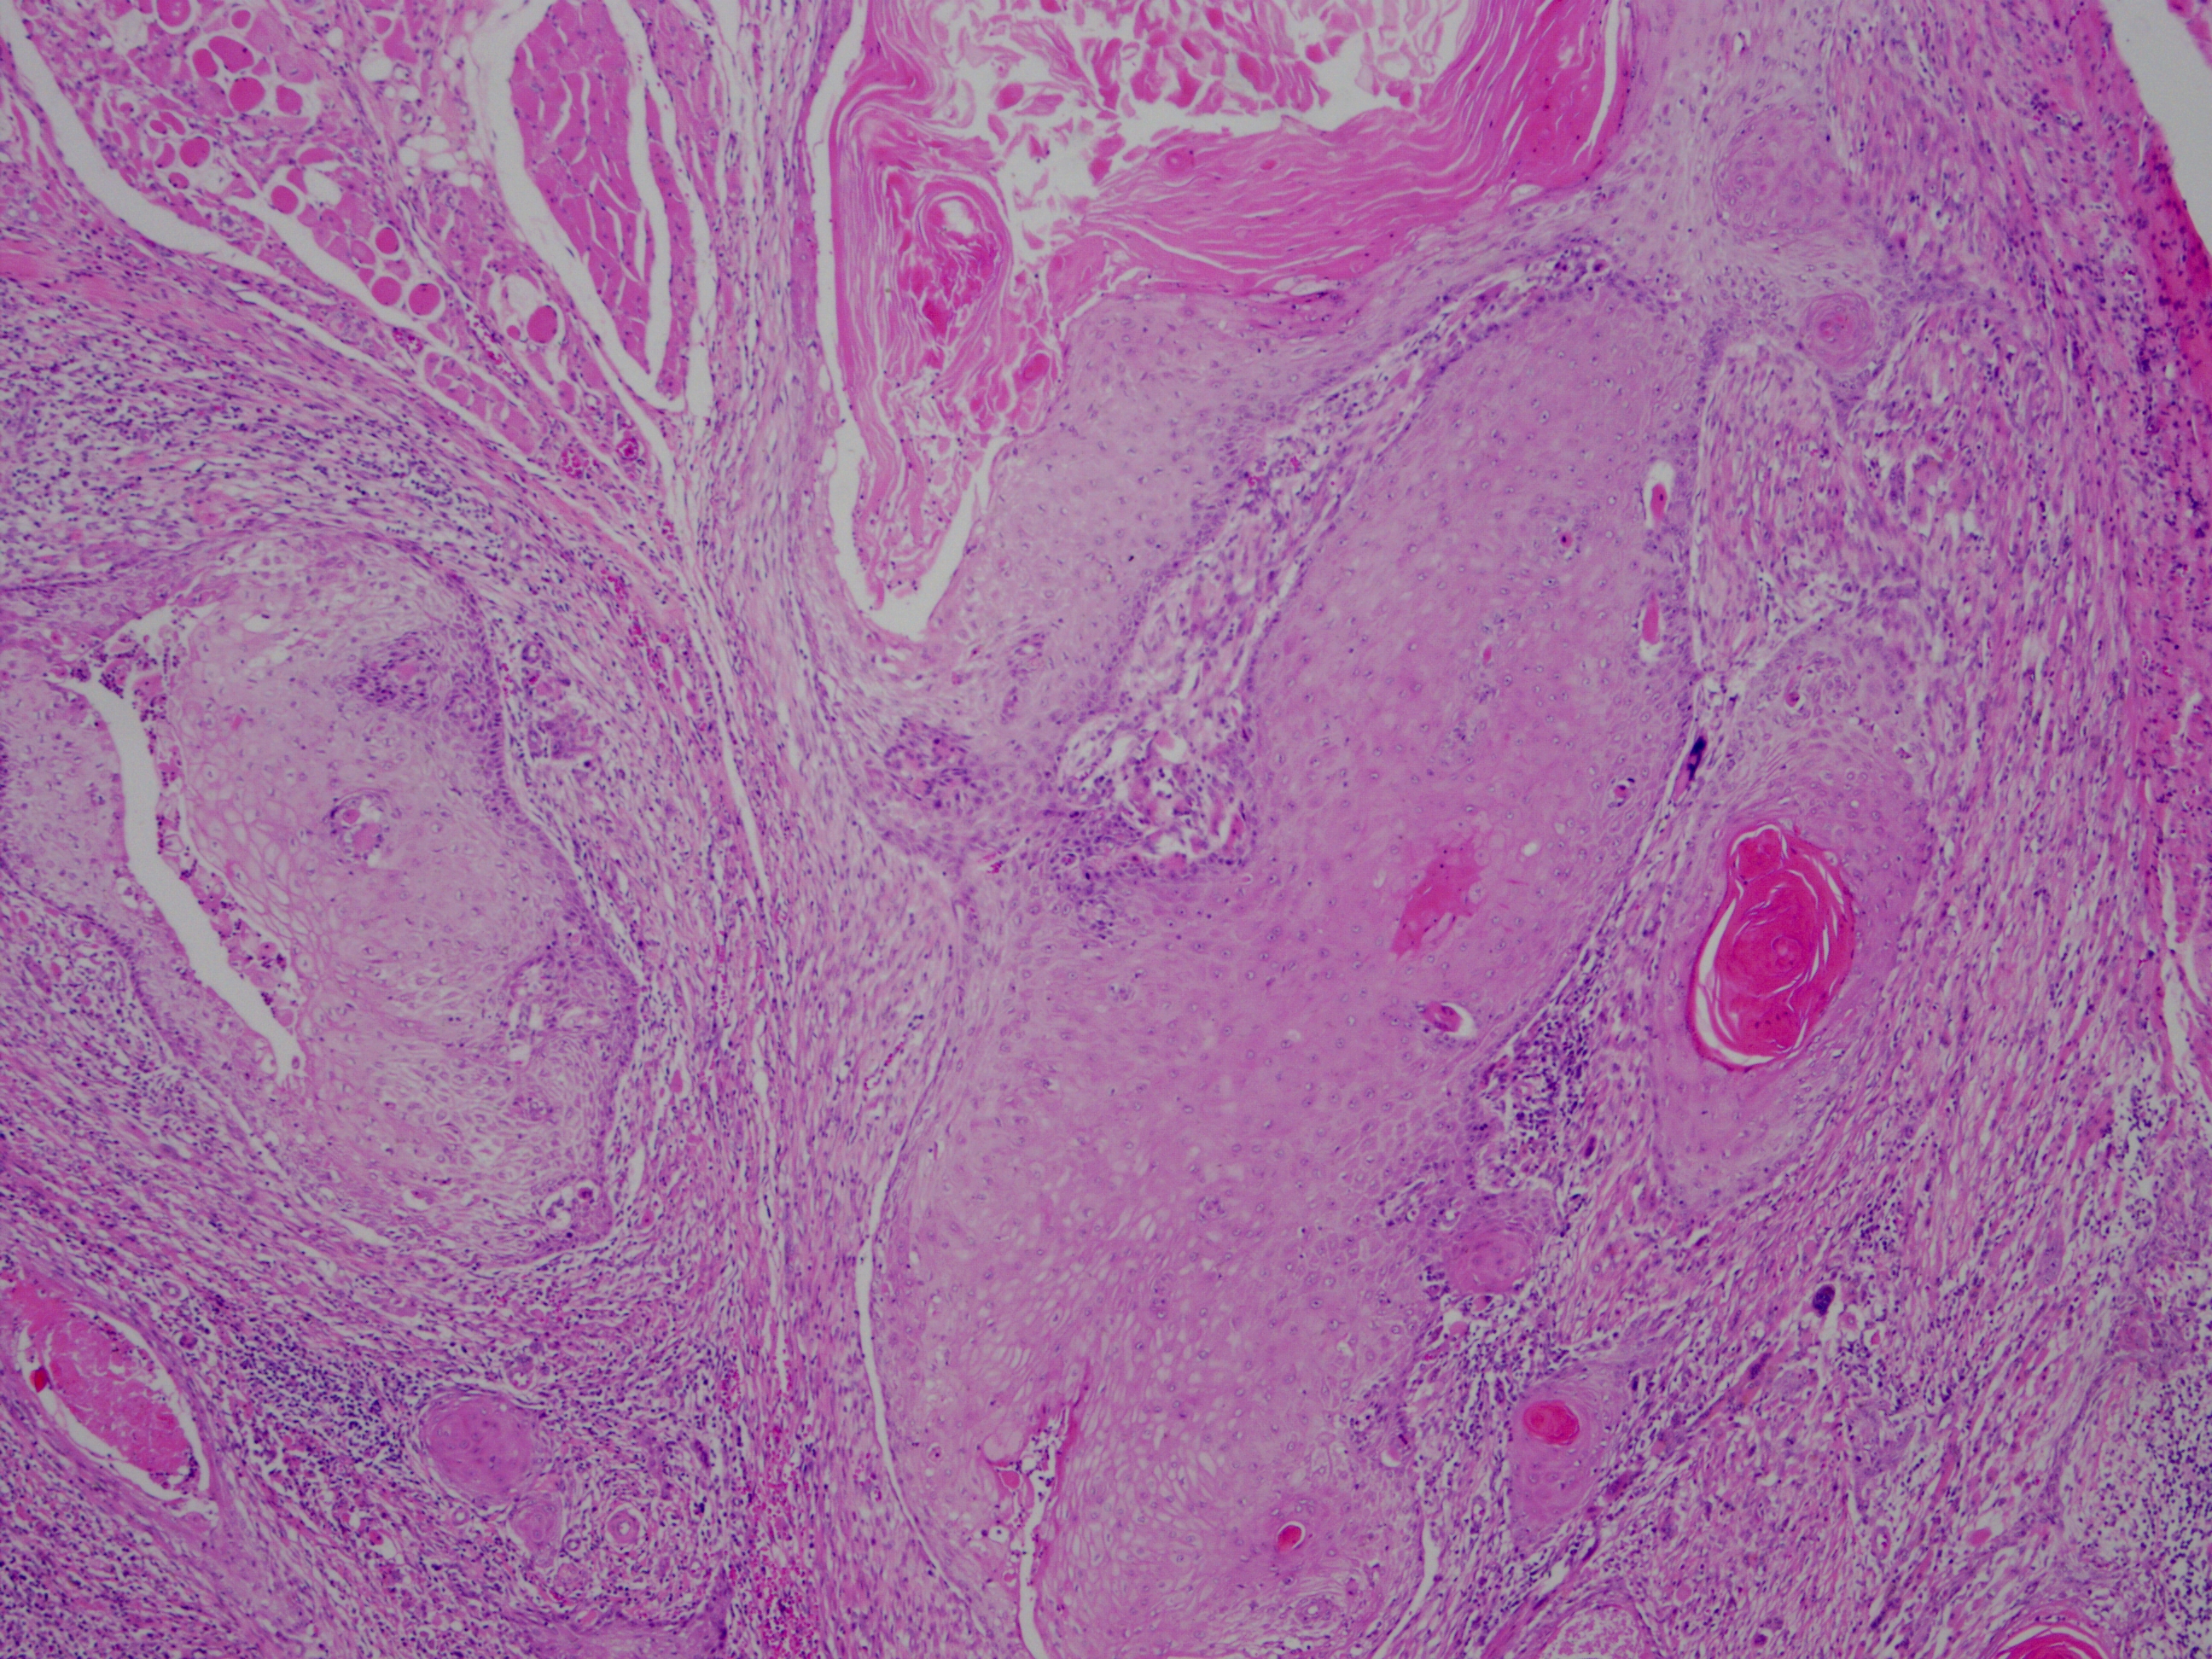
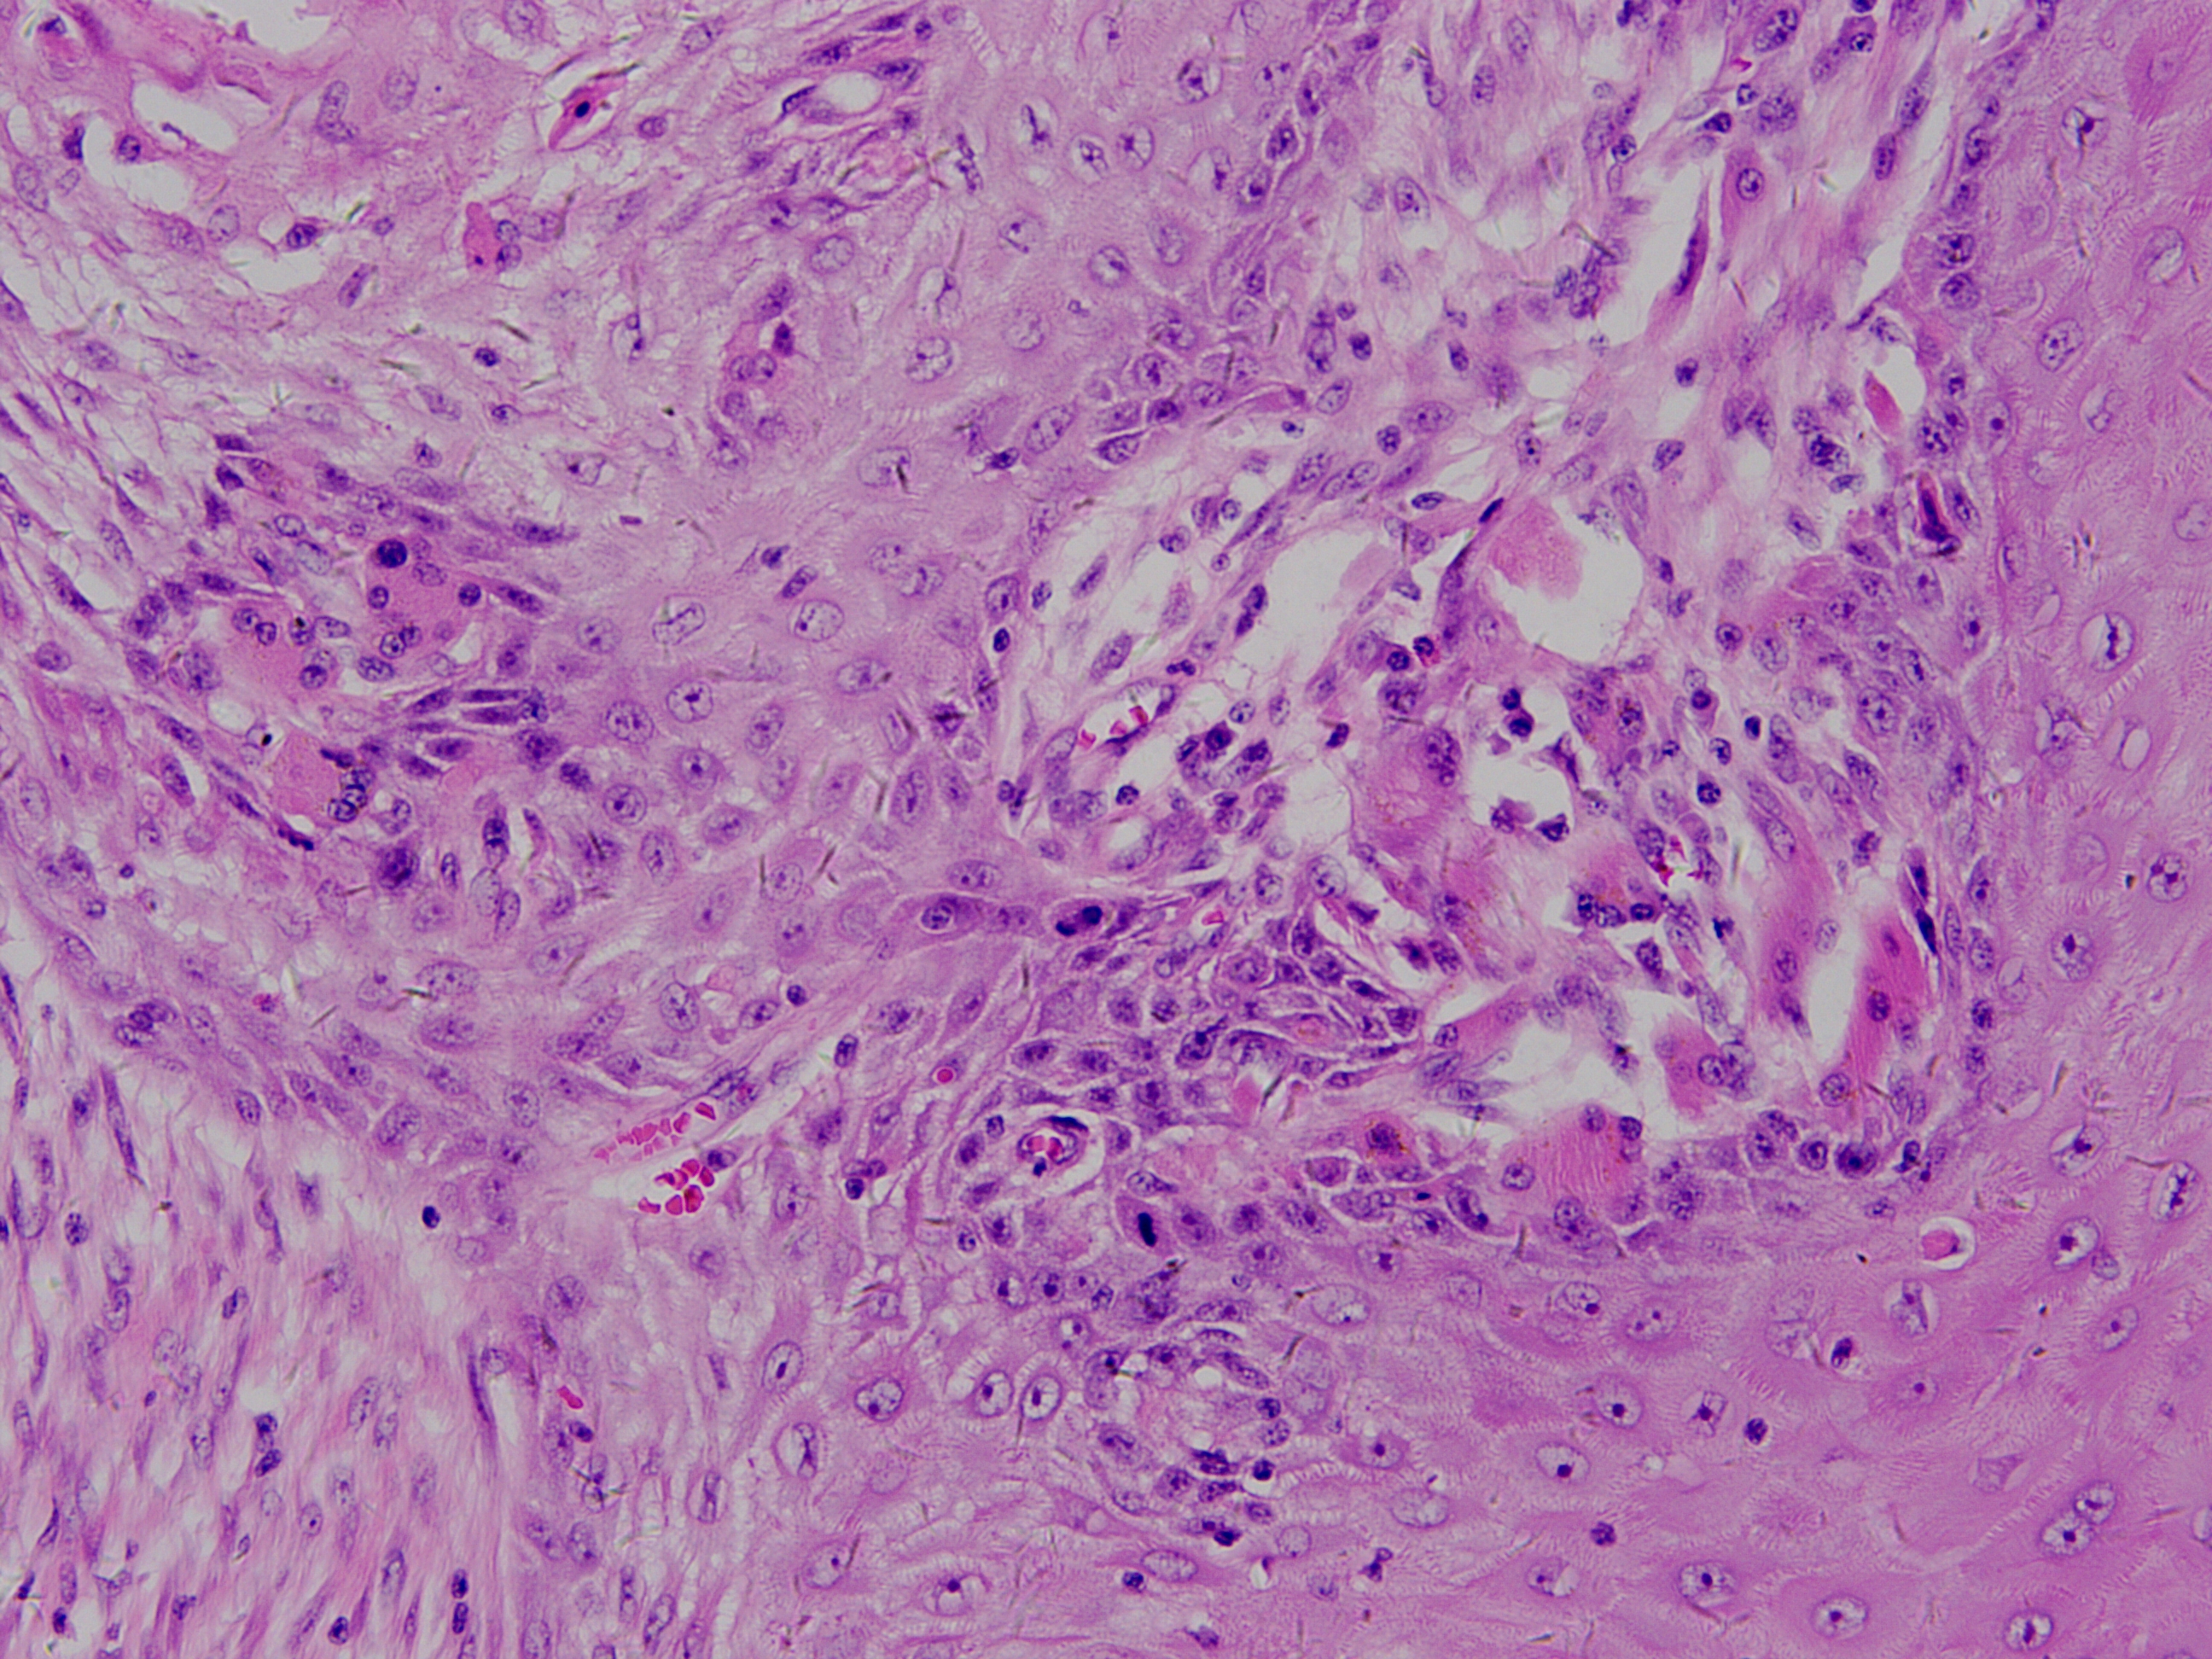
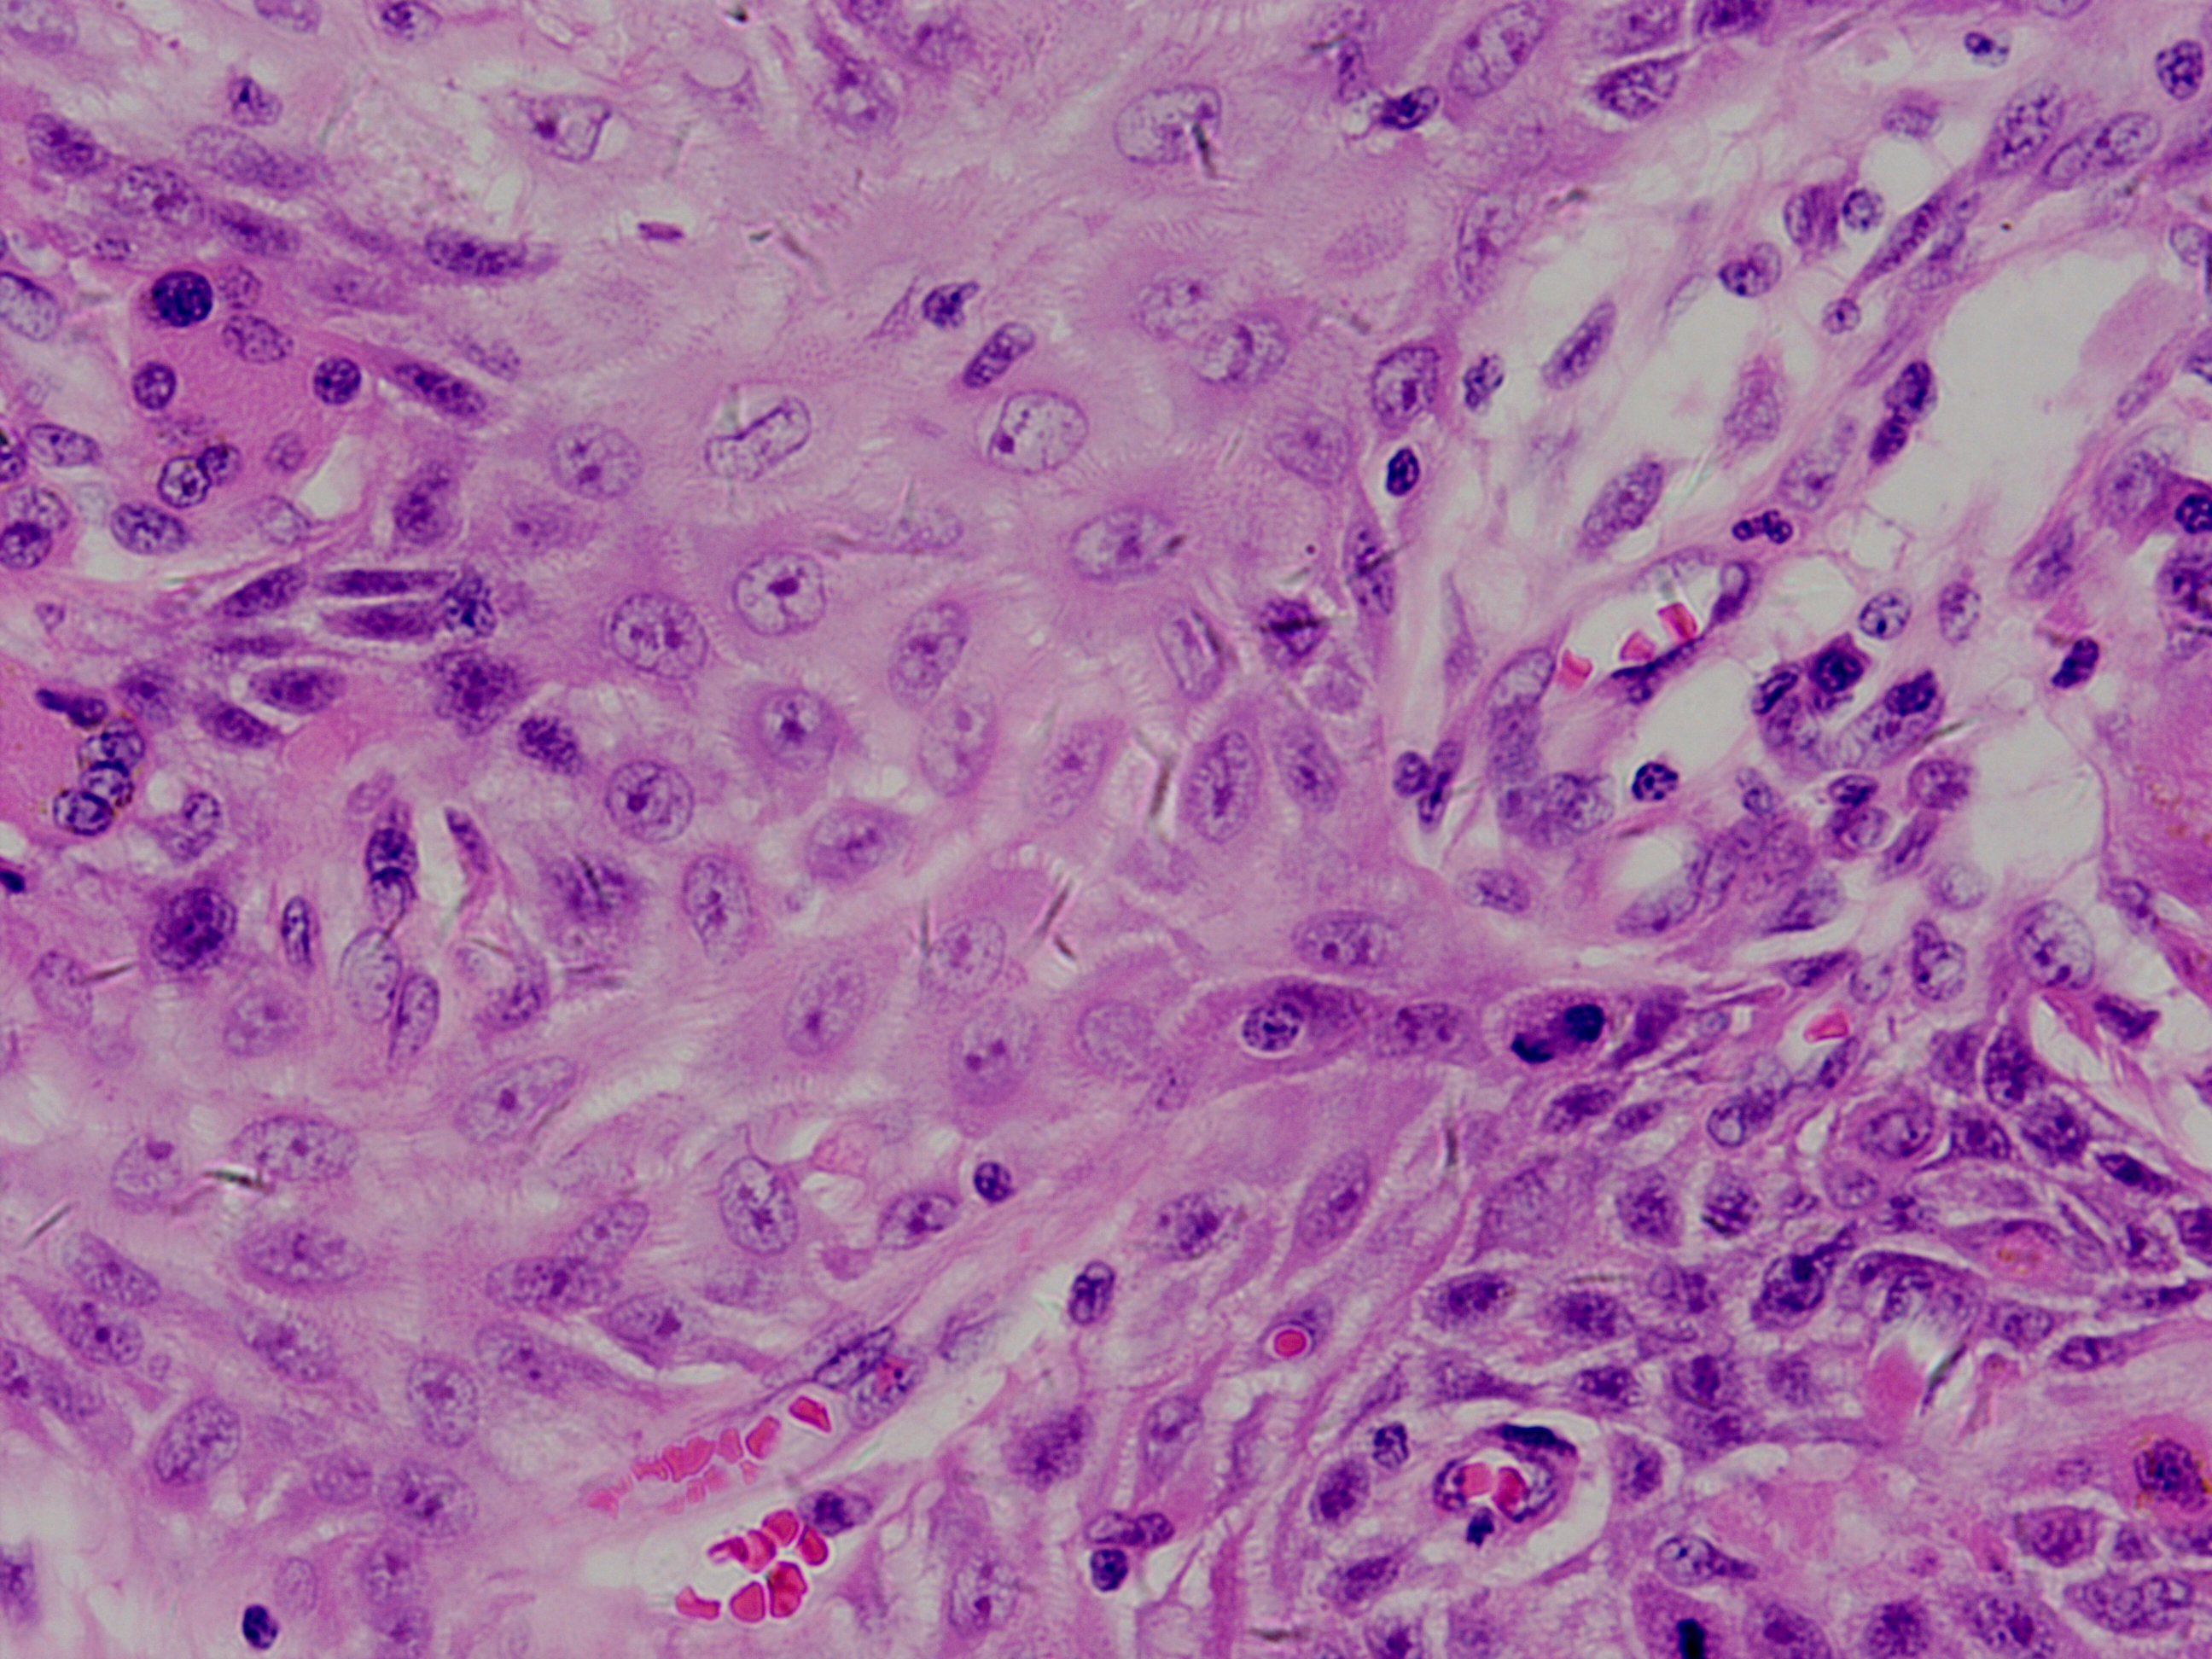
H&E-stained tissue from a patient who had surgery for a lesion of the tongue. The photos show the tumor core.
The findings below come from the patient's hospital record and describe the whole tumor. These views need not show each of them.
{"diagnosis": "squamous cell carcinoma", "differentiation": "moderately differentiated", "recorded_in_chart": {"perineural_invasion": true, "vascular_invasion": false, "lymph_node_metastasis": false, "resection_margin": "clear of tumor"}}